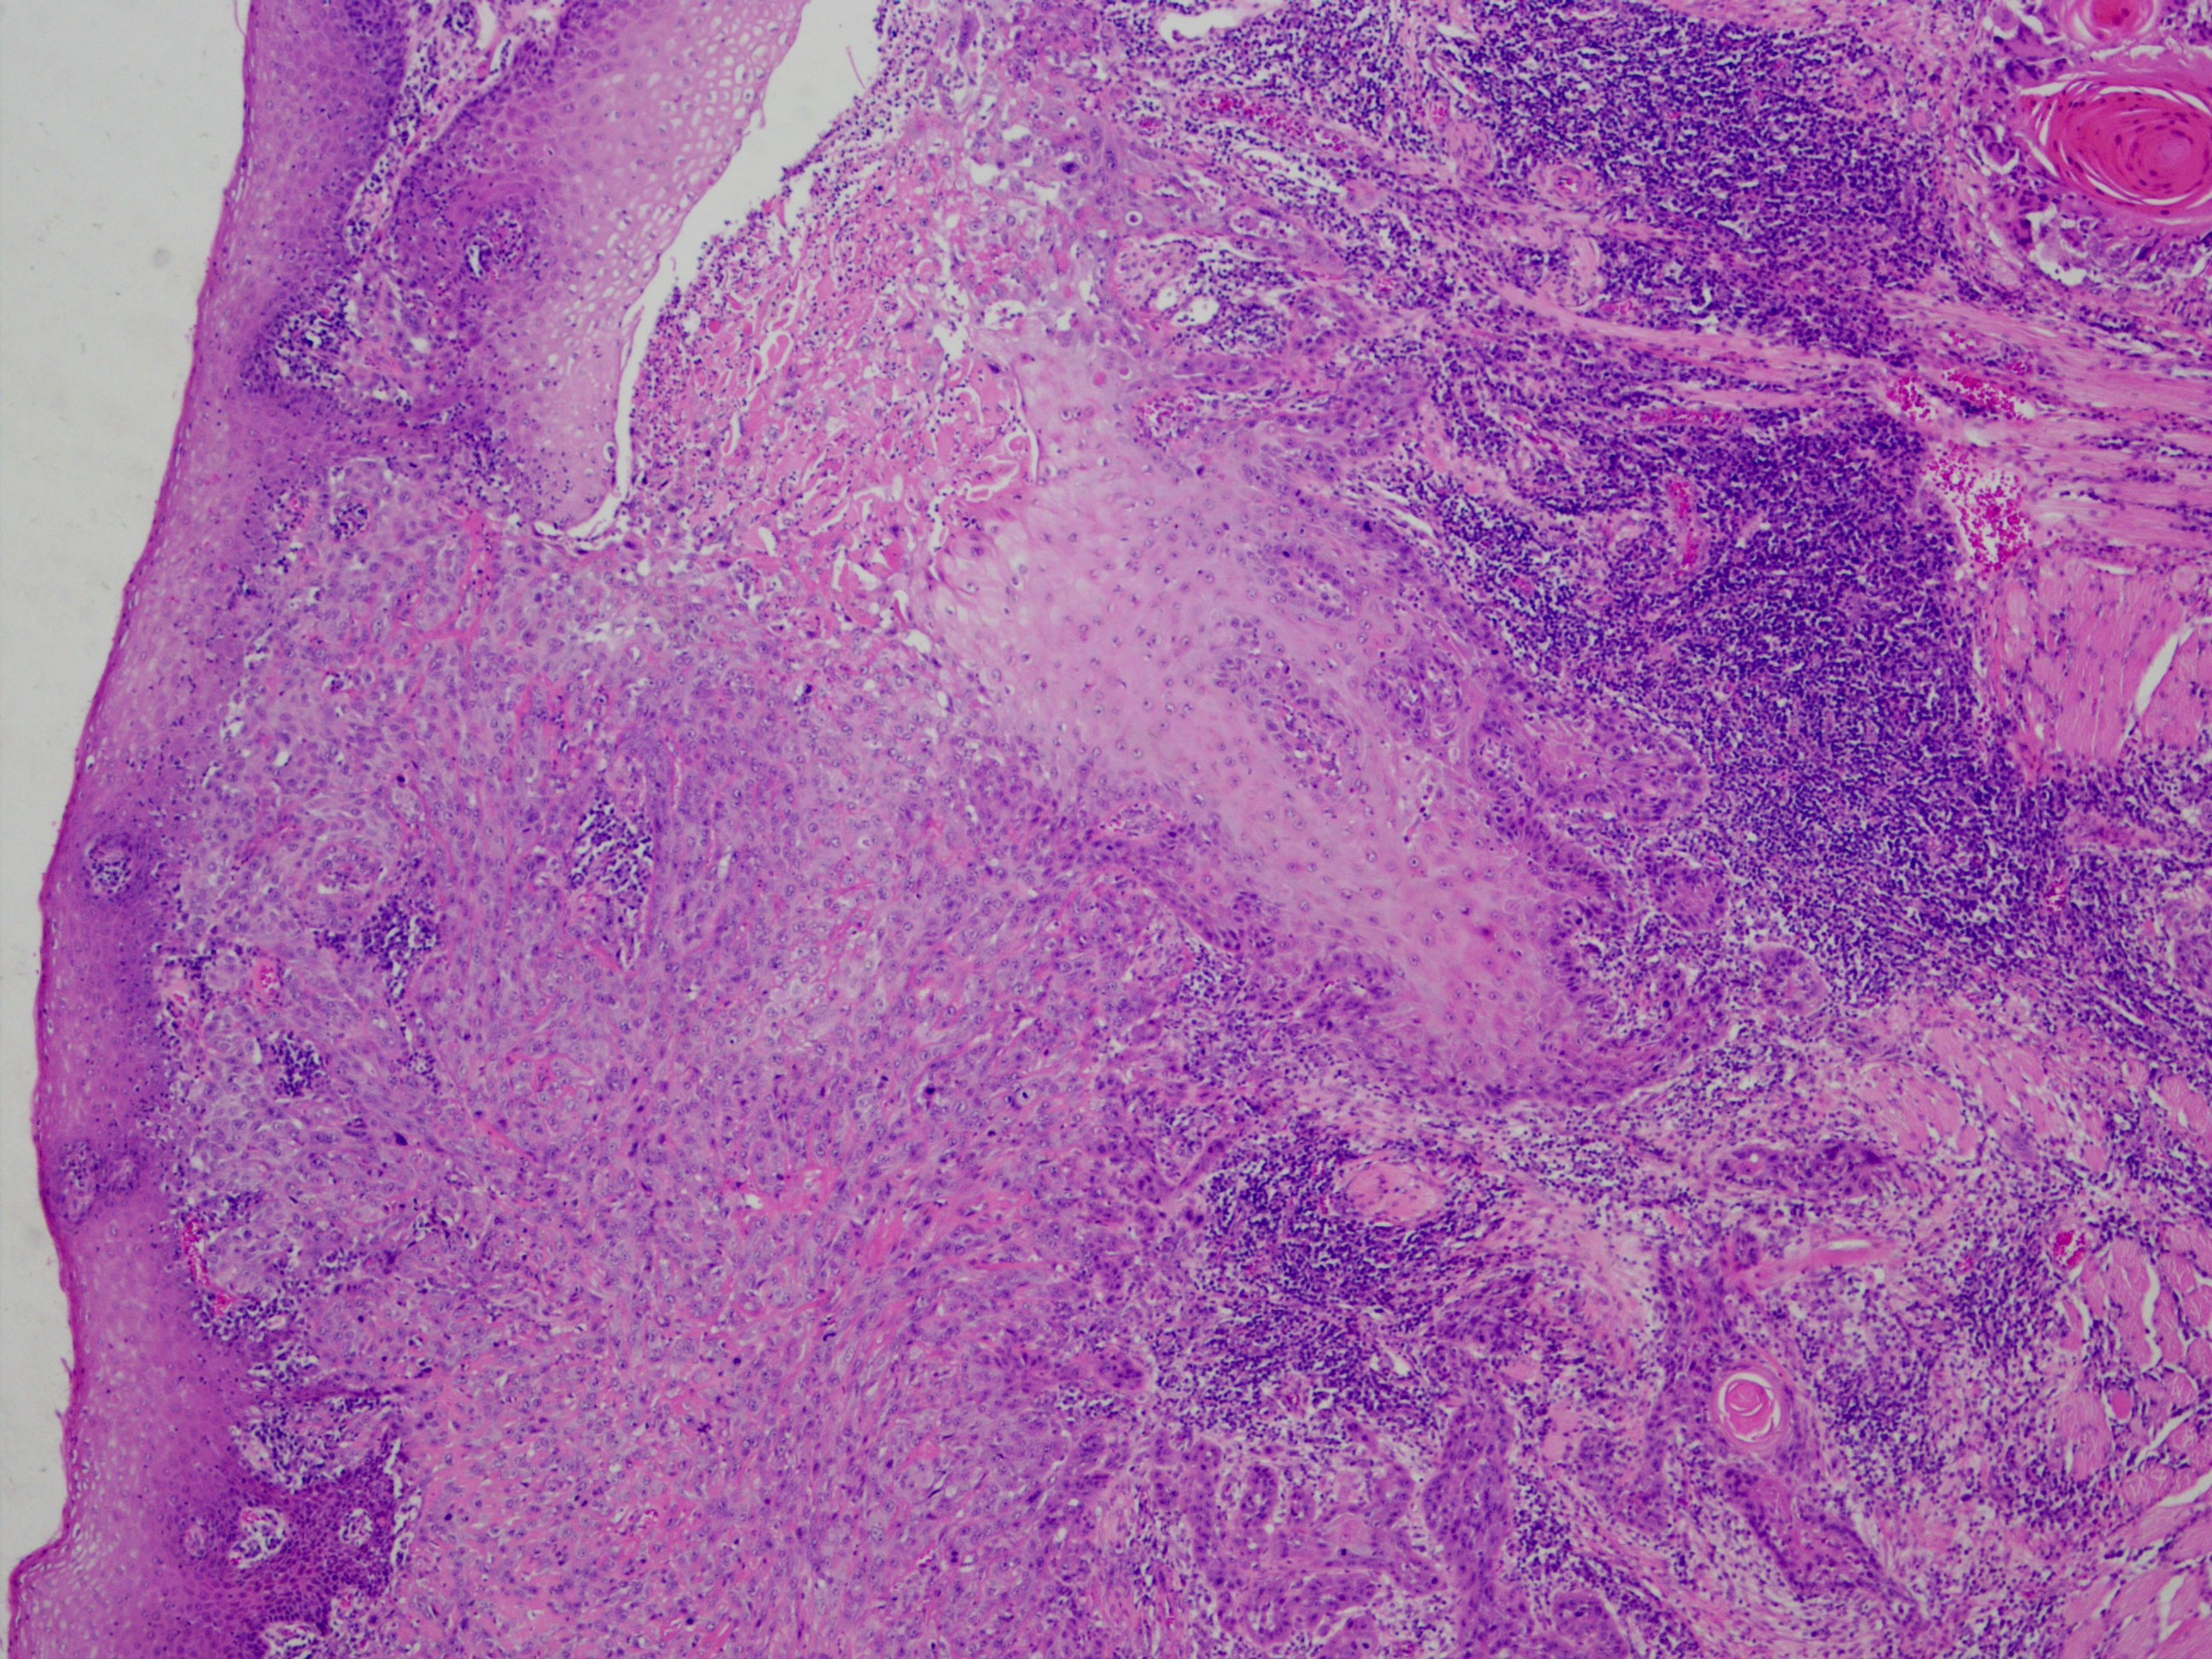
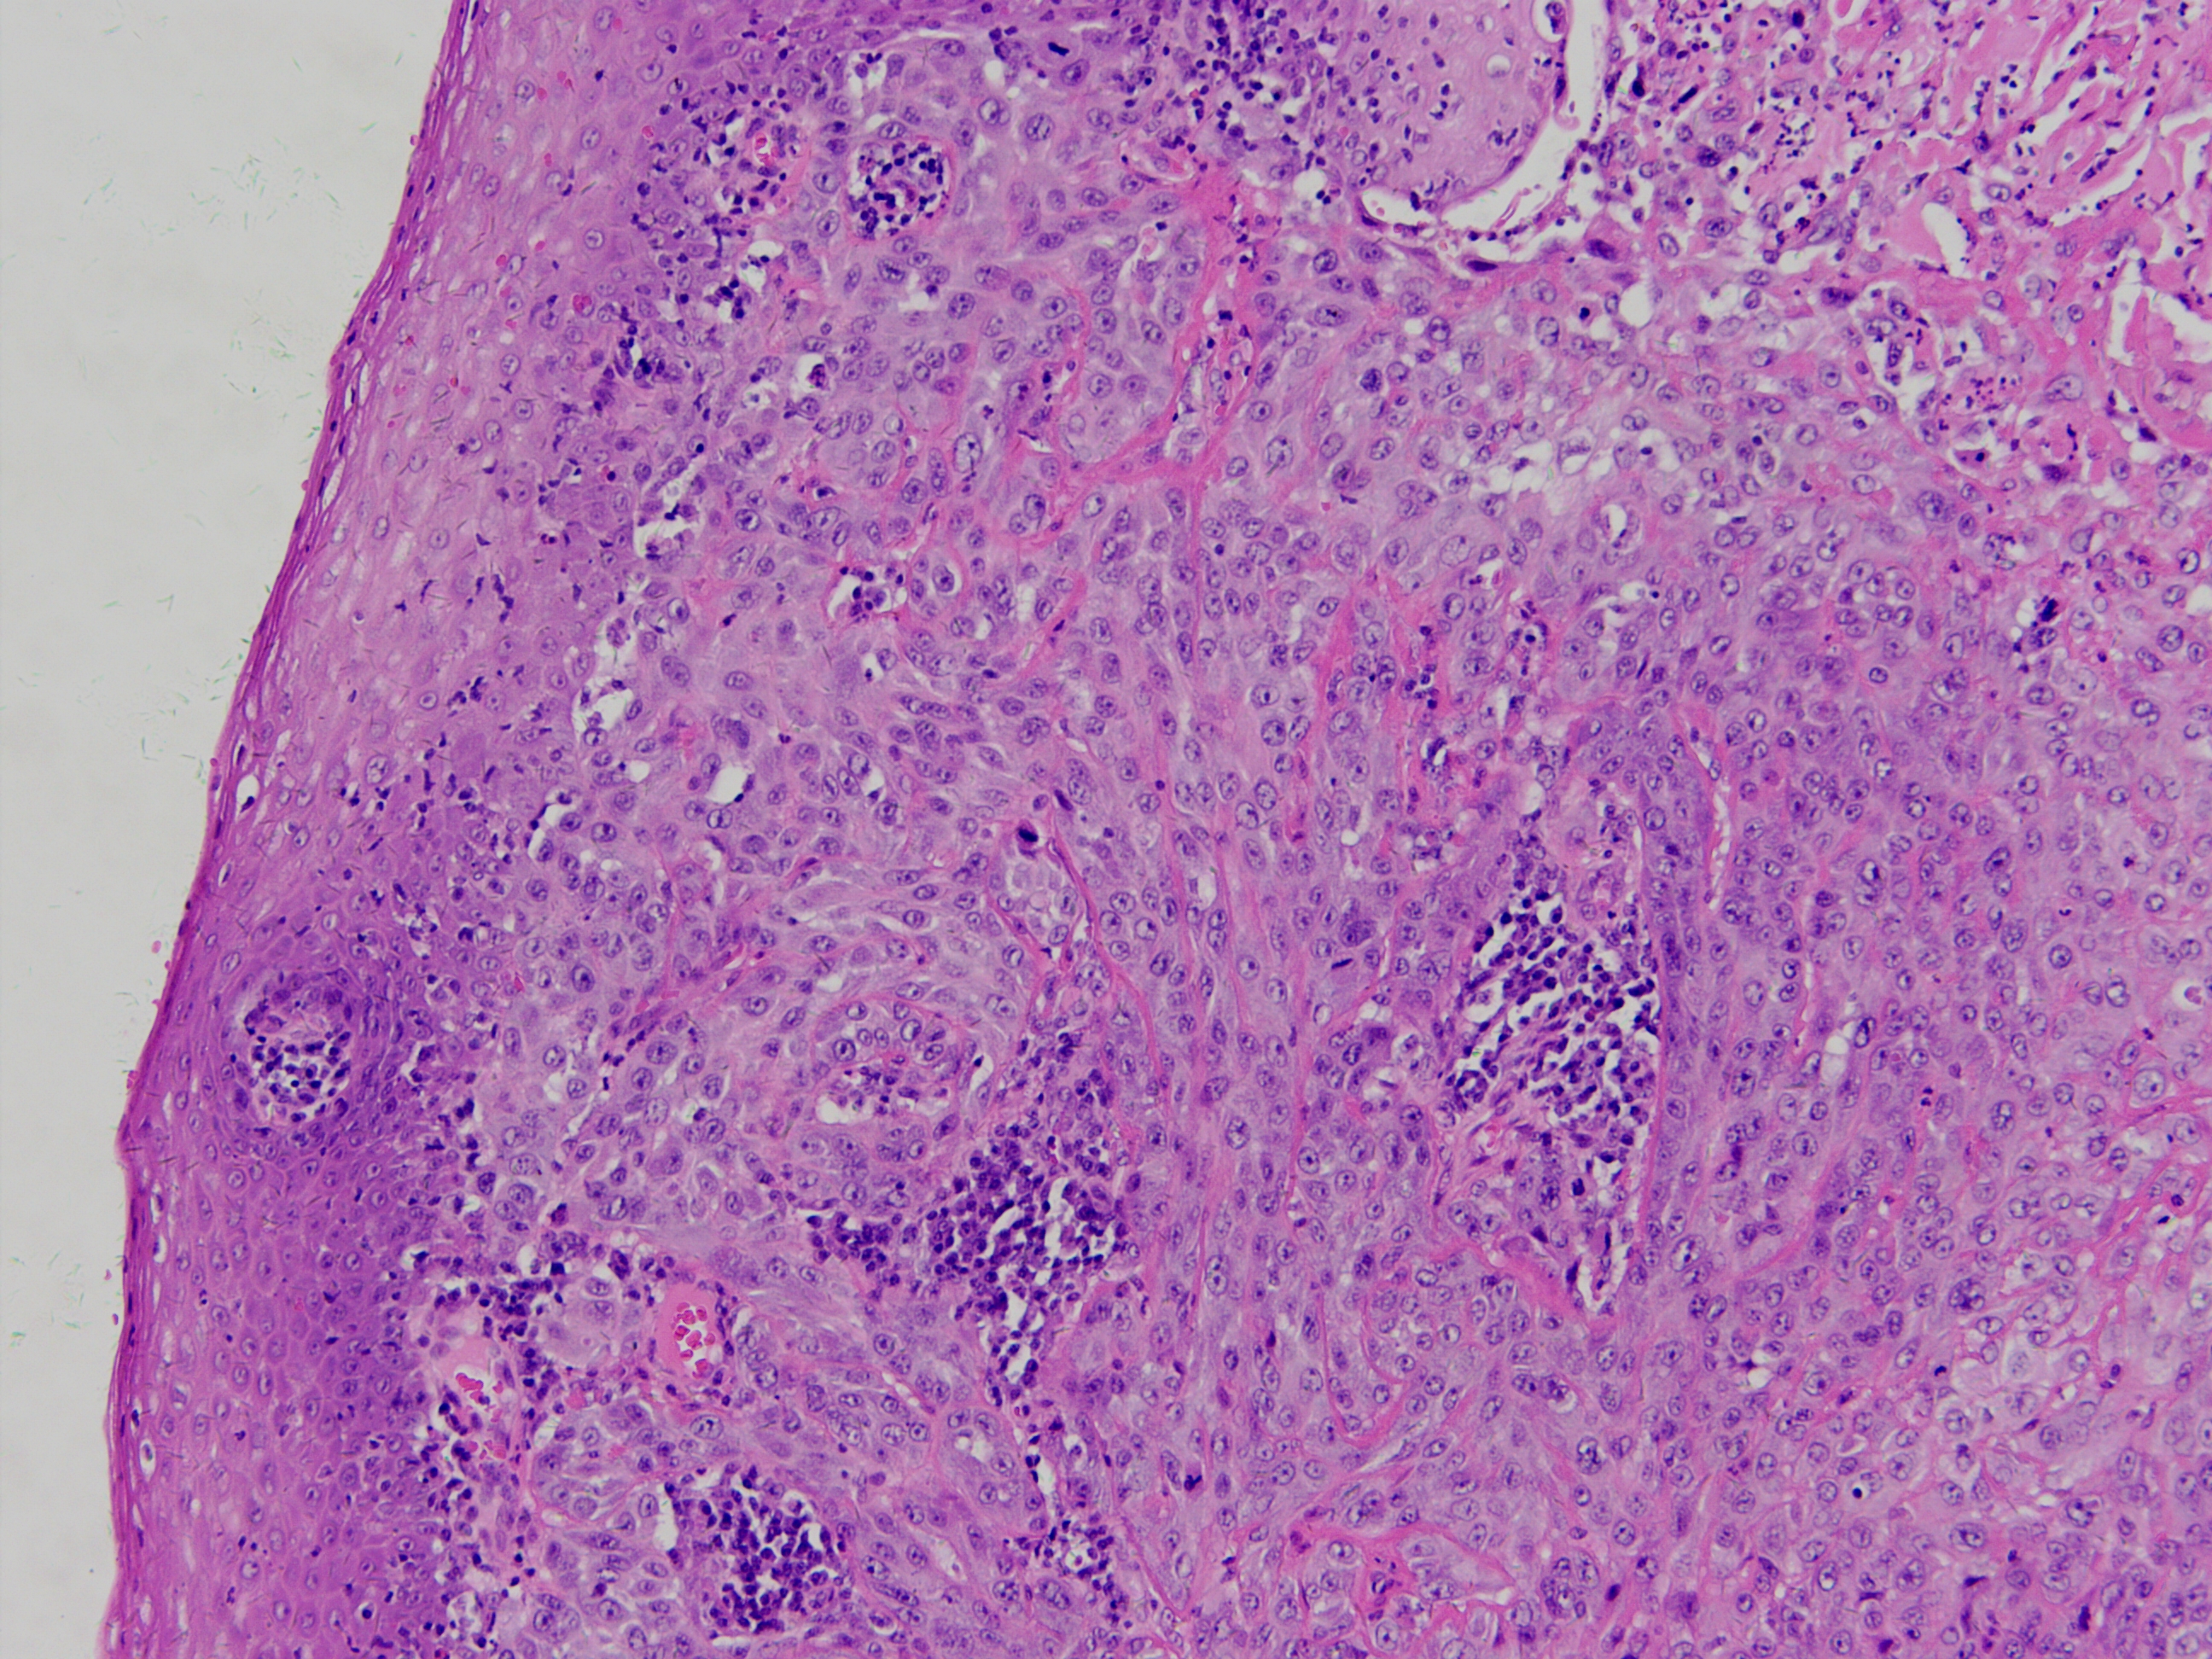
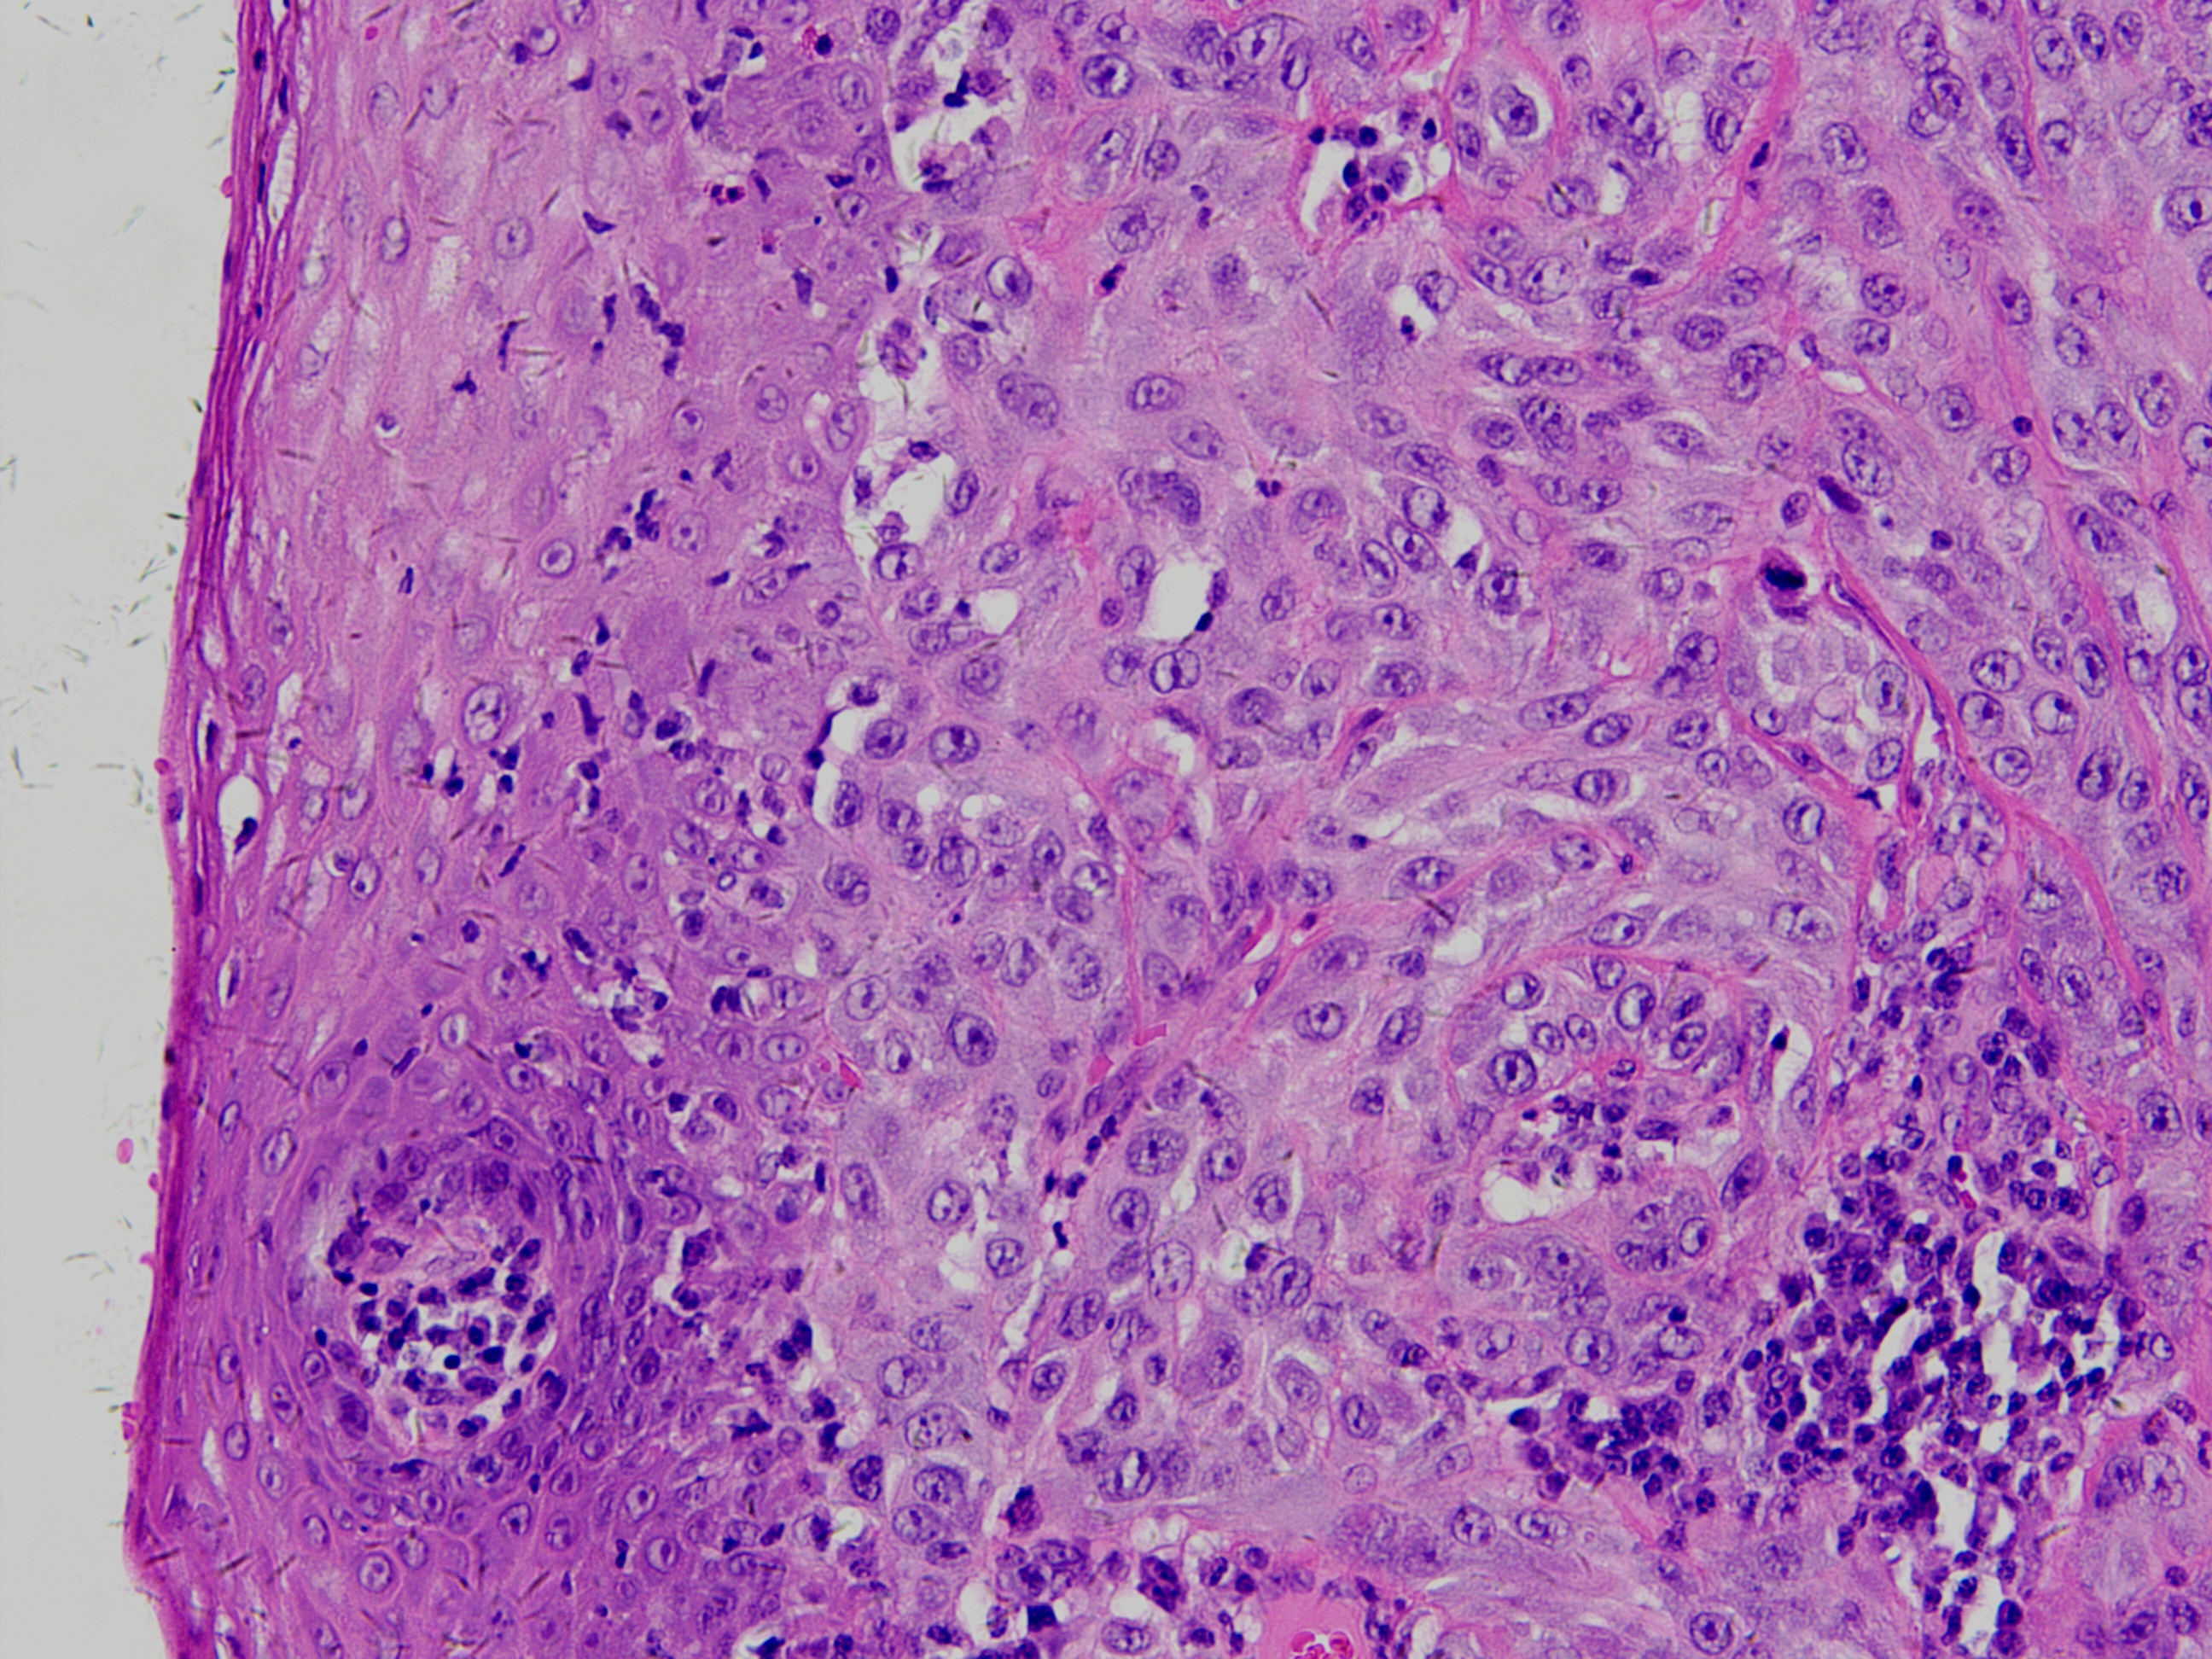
Formalin-fixed, paraffin-embedded tissue from the tongue, stained with H&E; three views of one area from the lesion using 4x, 10x and 20x objectives, in that order.
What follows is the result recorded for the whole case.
Pathology gave a diagnosis of squamous cell carcinoma, moderately differentiated.